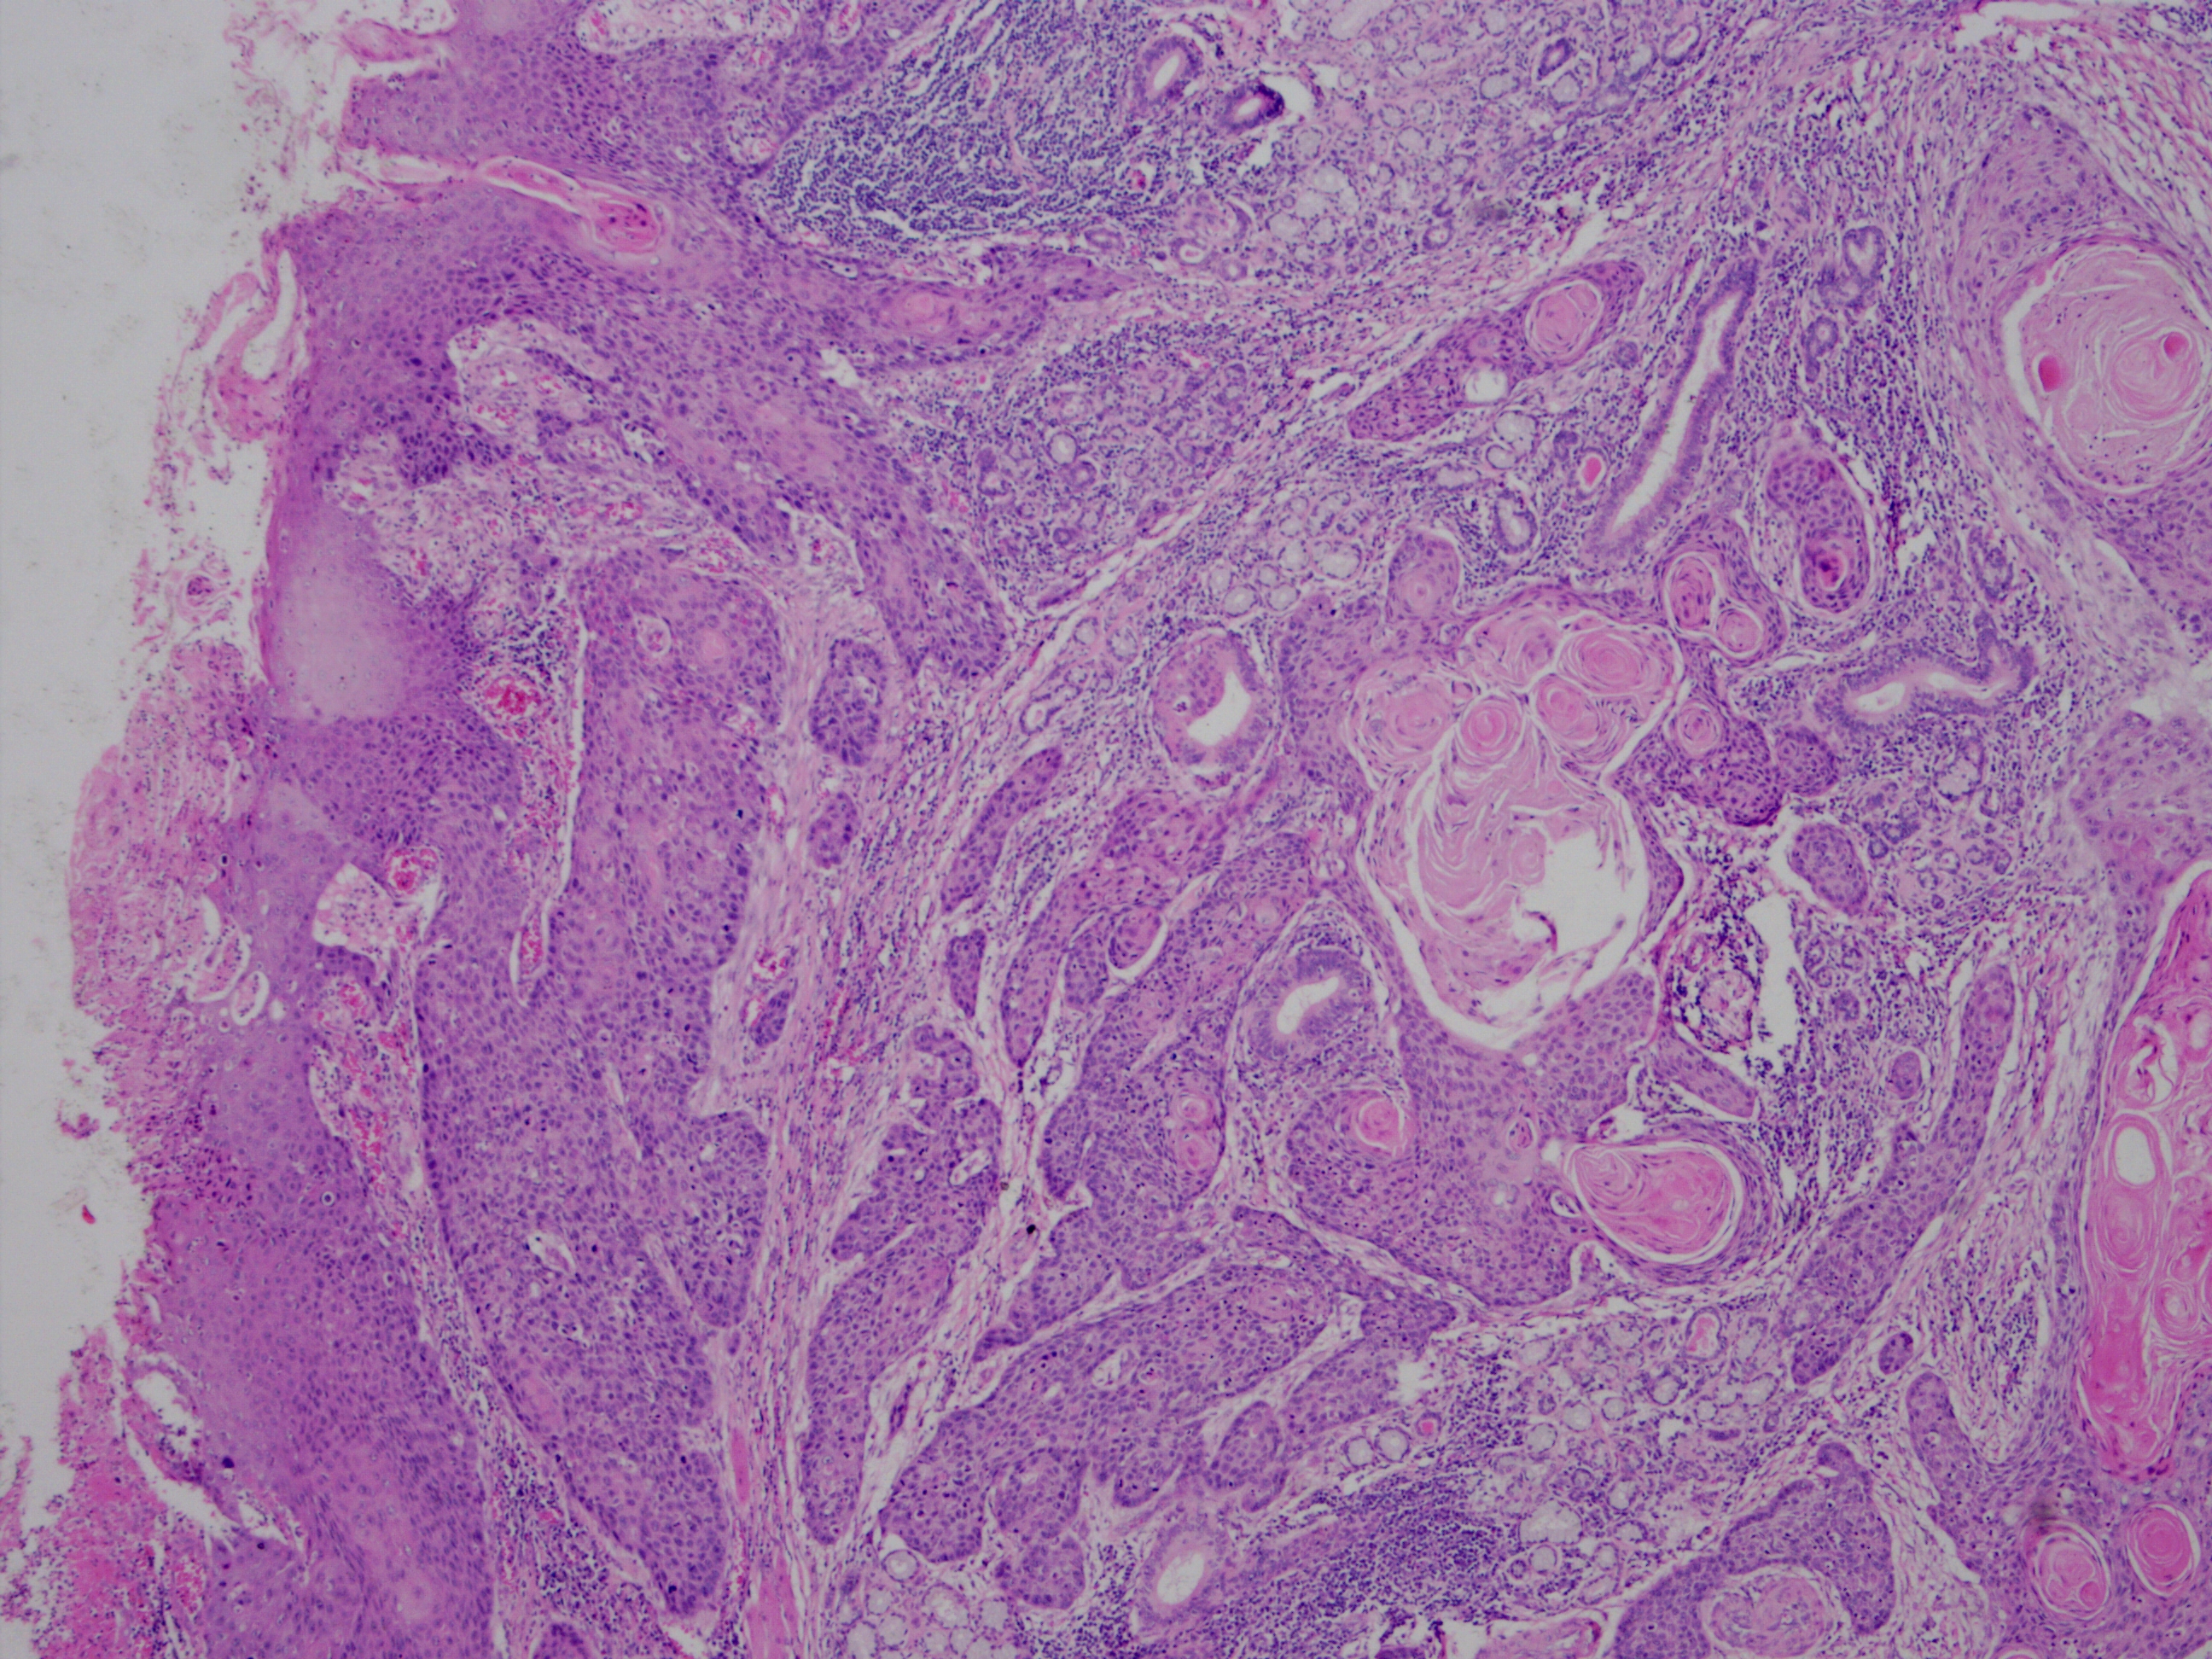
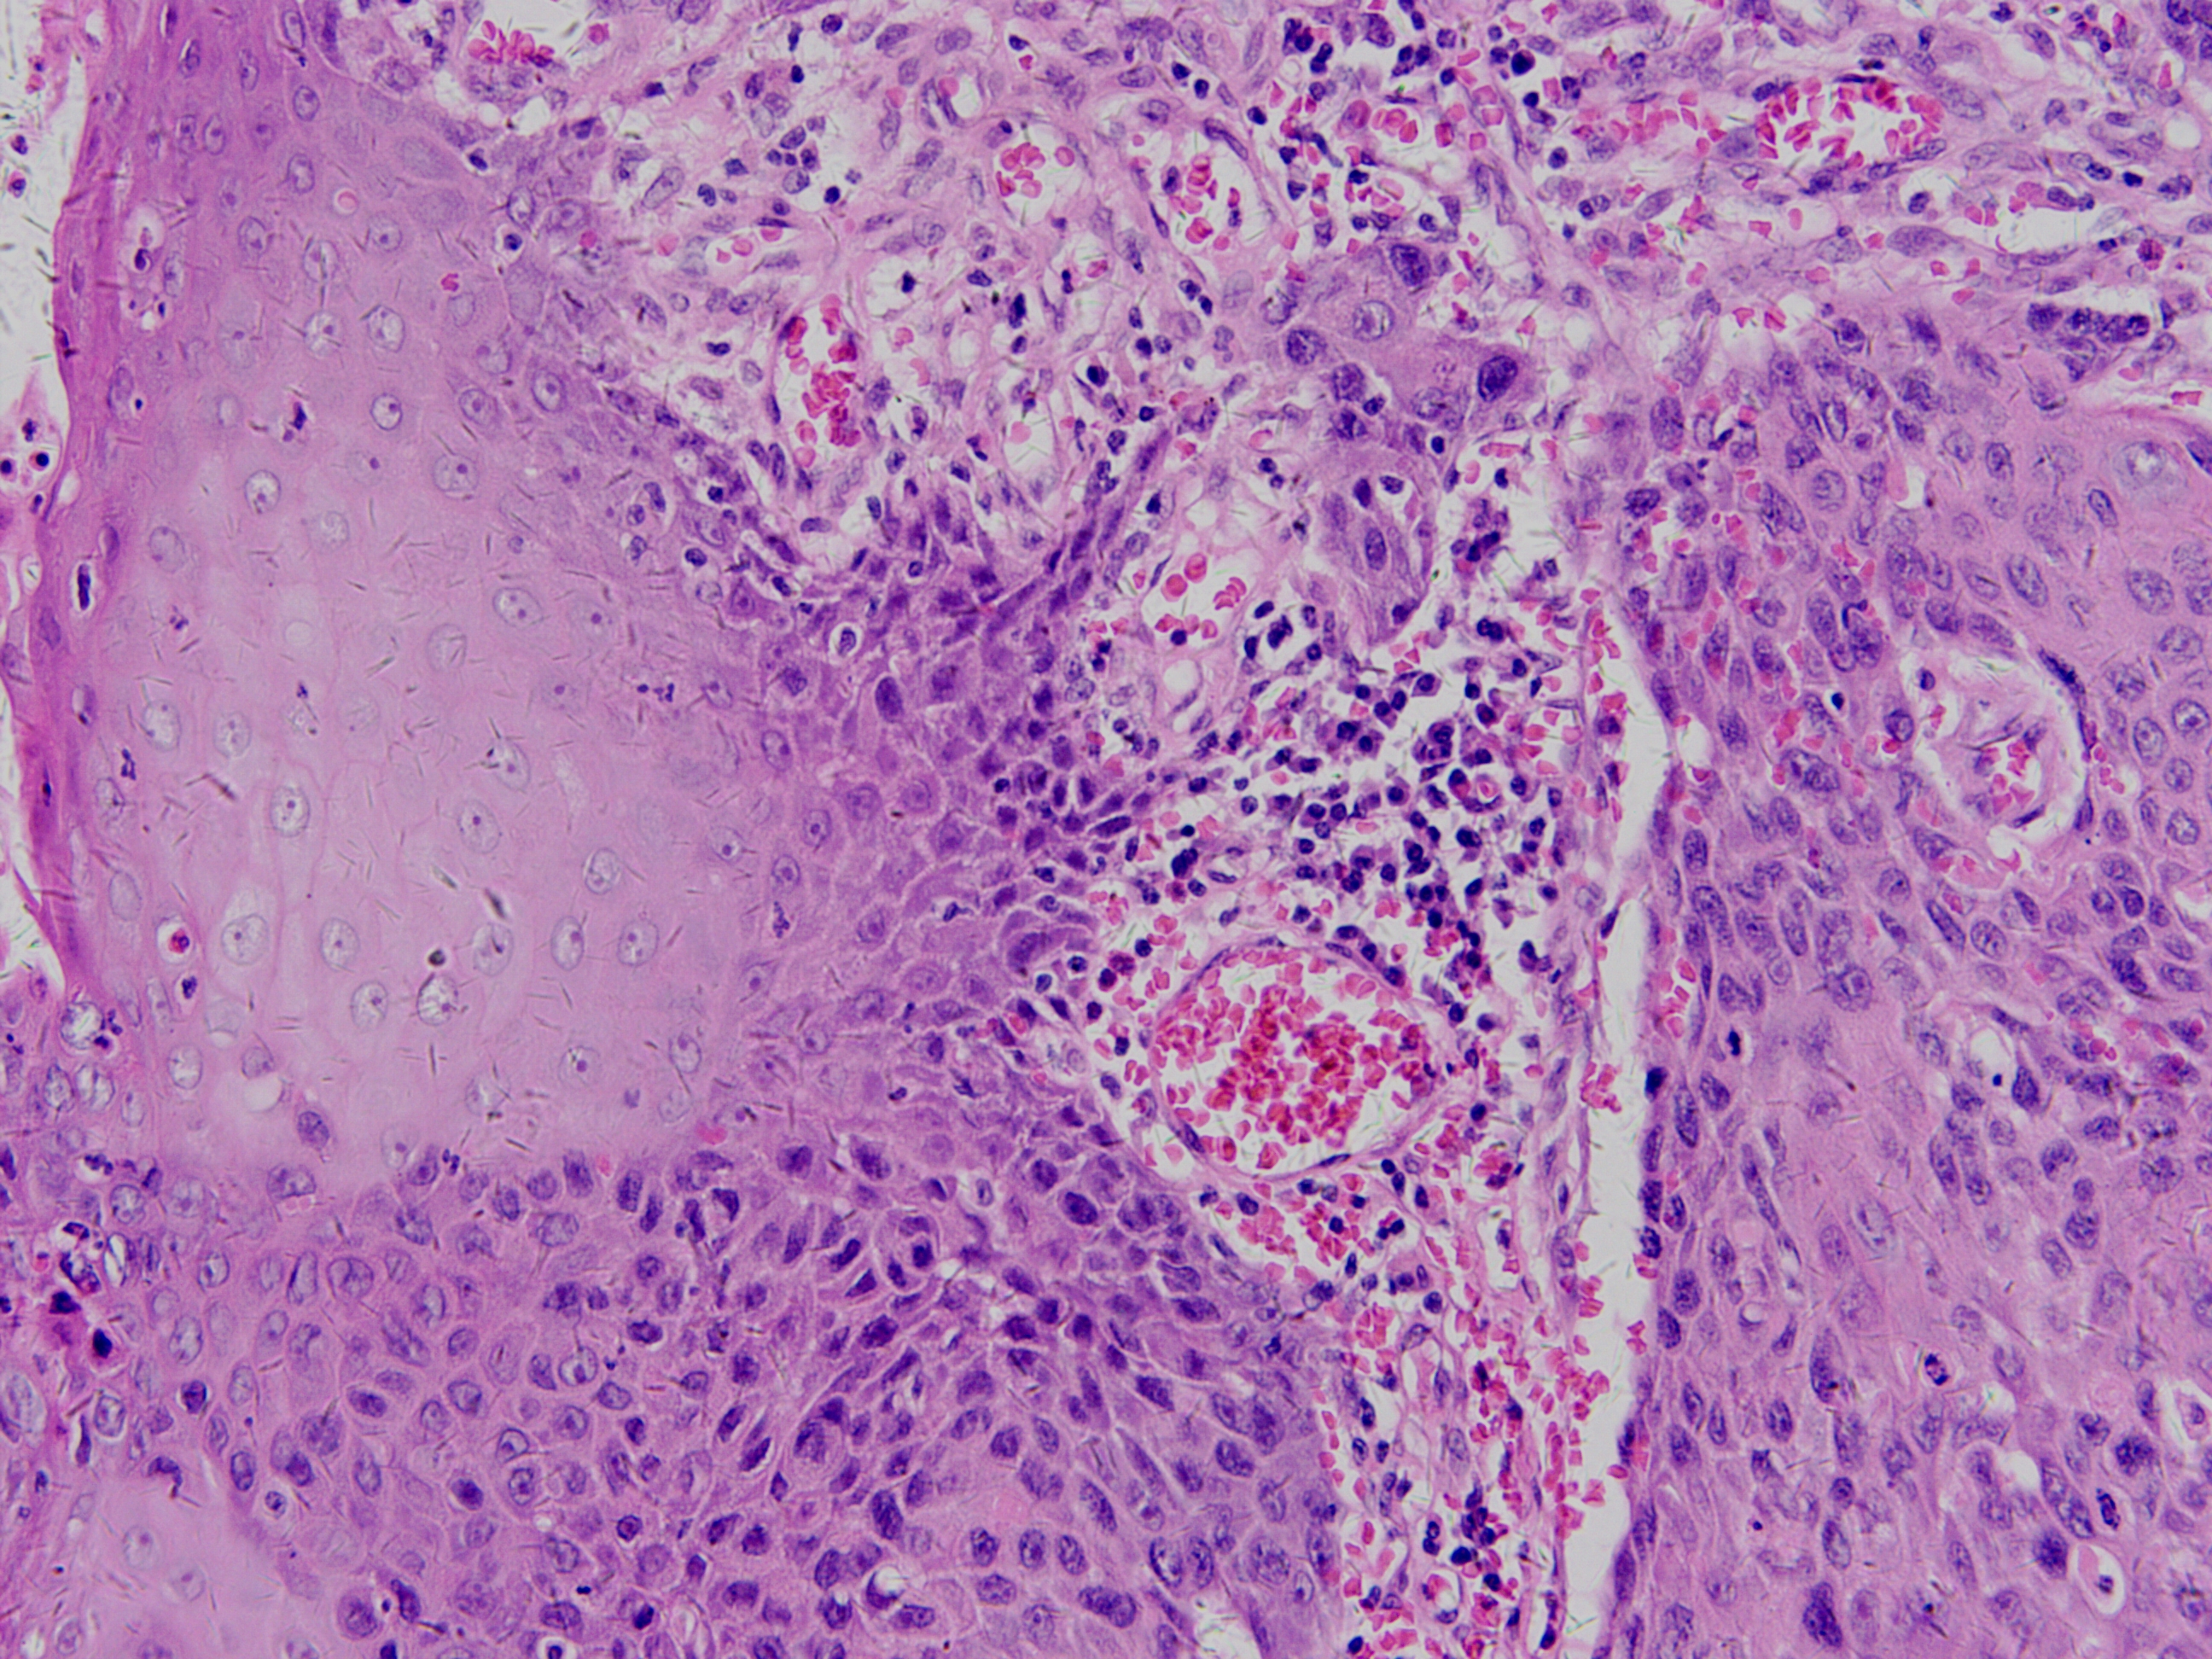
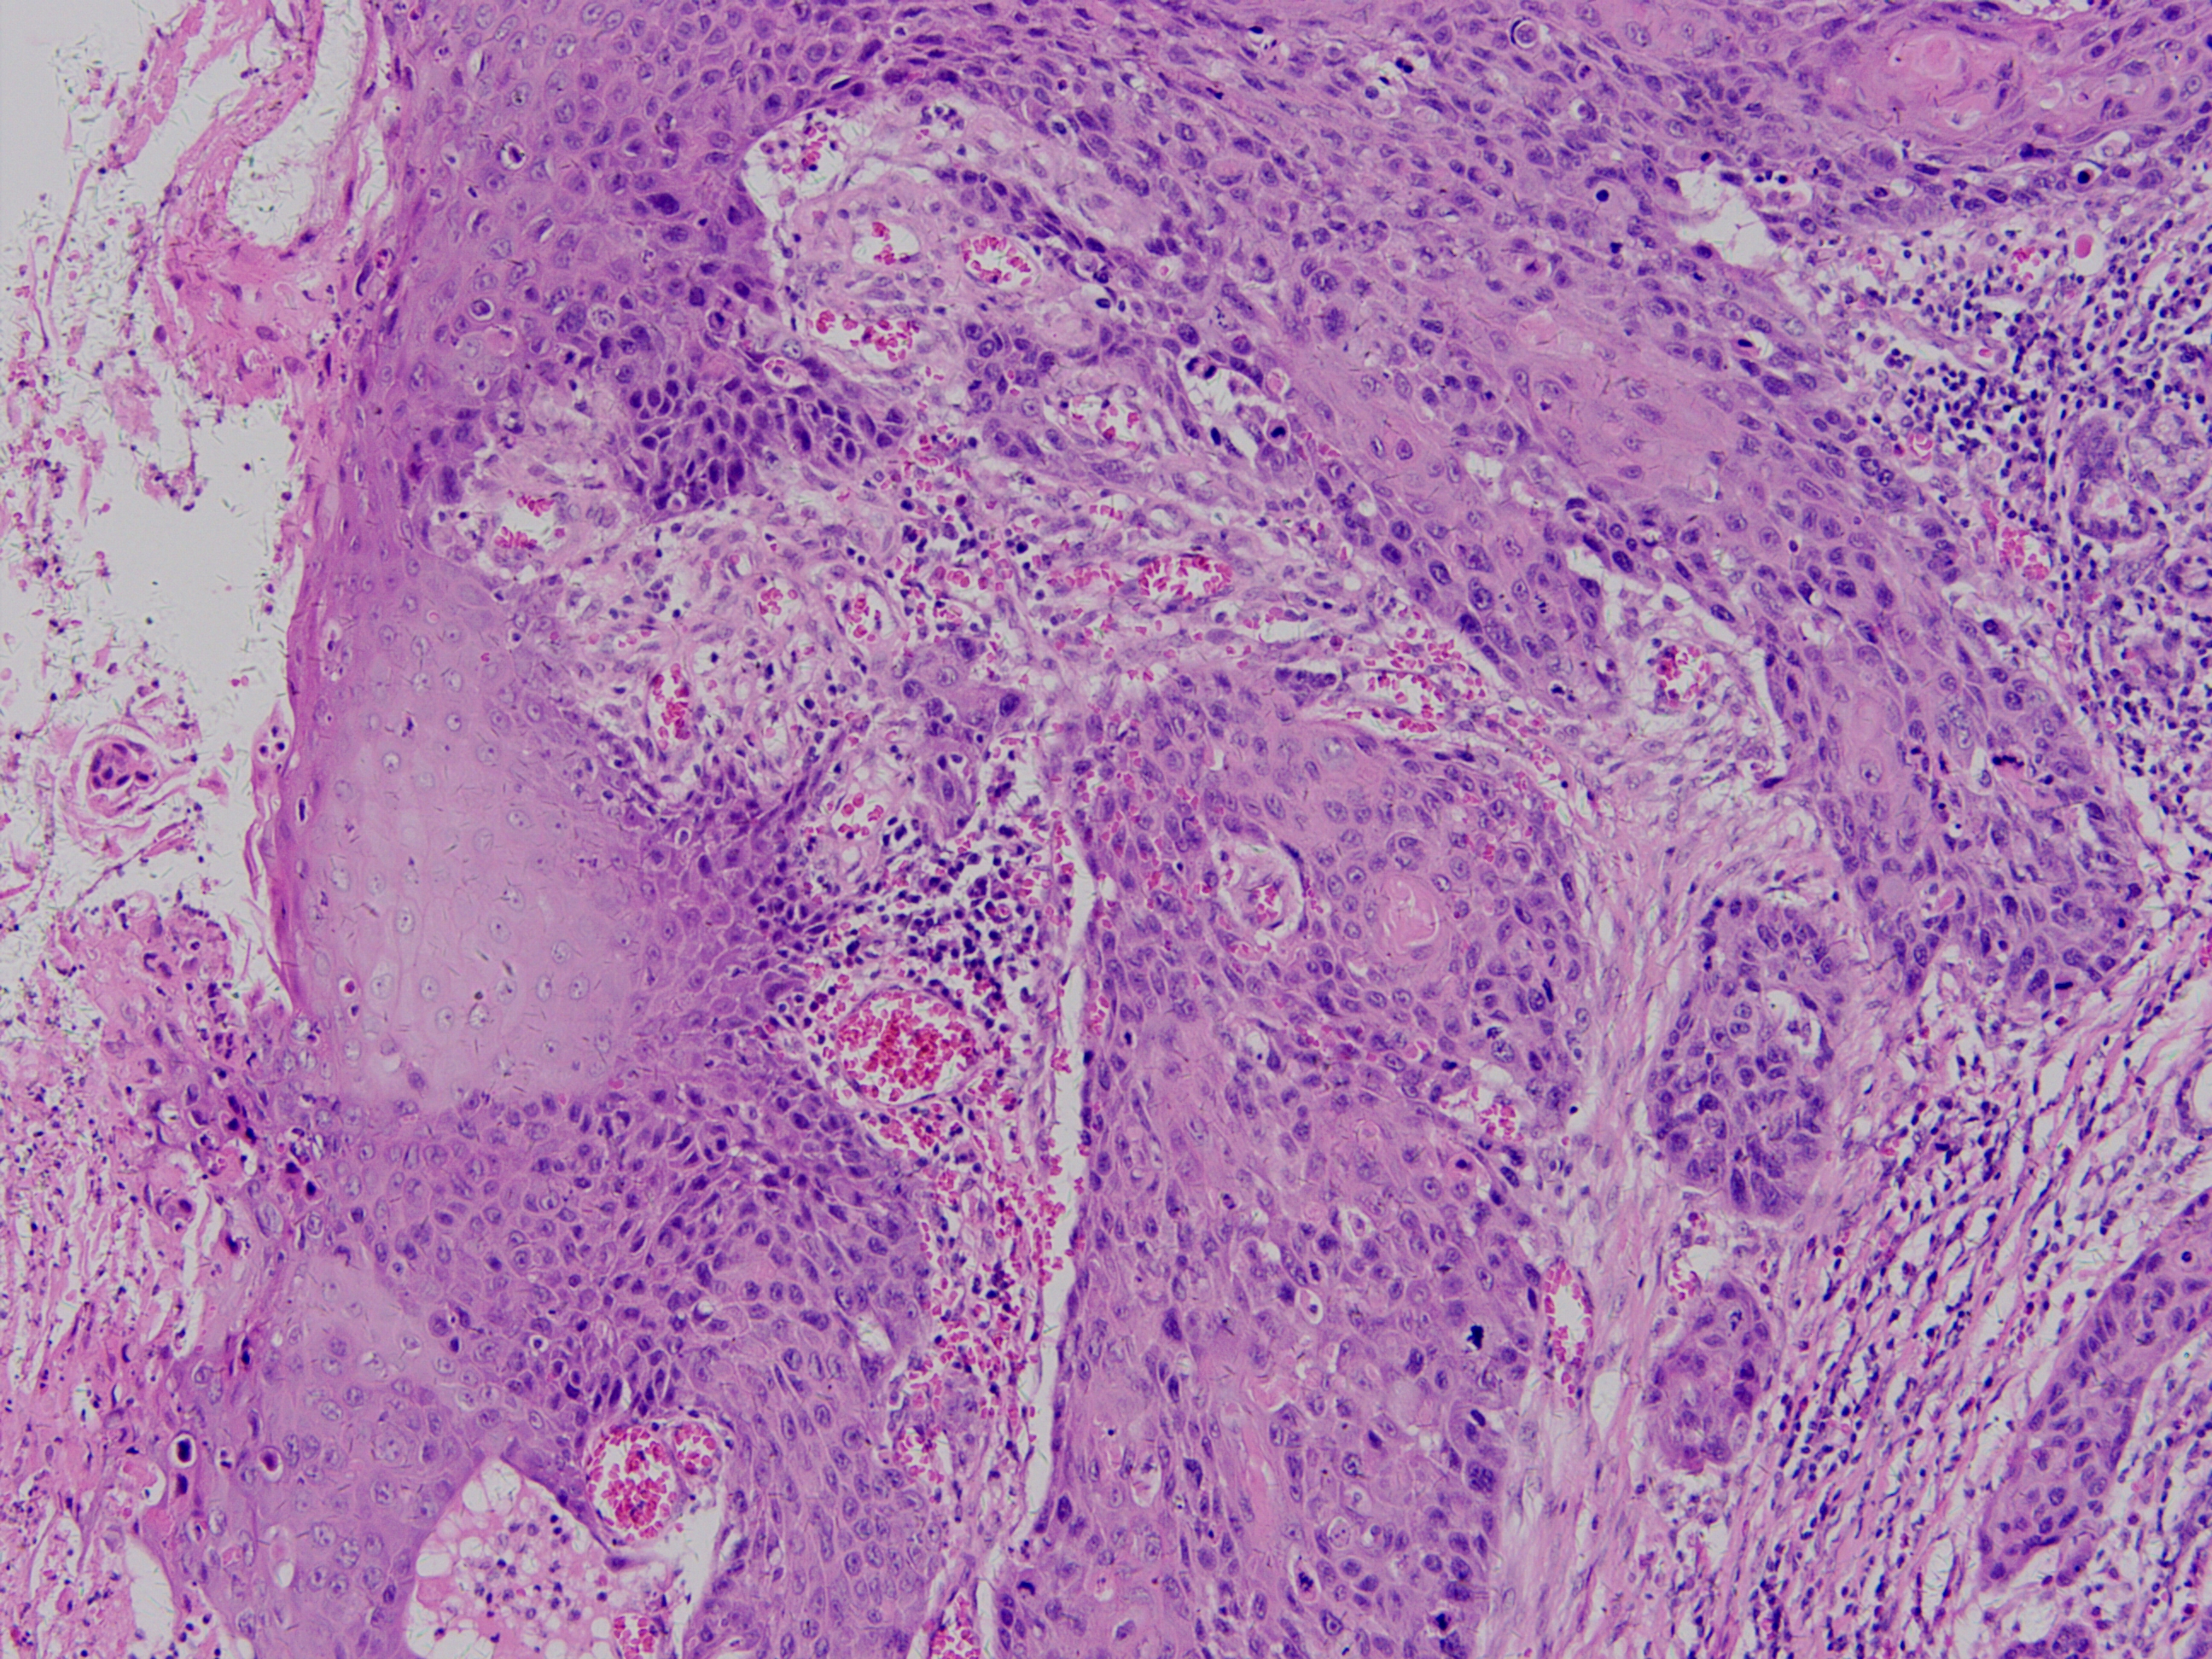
H&E-stained tissue from a patient who had surgery for a lesion of the gingiva or jaw. The photos show the tumor using 4x, 20x and 10x objectives, in that order.
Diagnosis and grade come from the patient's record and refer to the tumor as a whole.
The diagnosis is moderately differentiated squamous cell carcinoma of the gingiva or jaw.